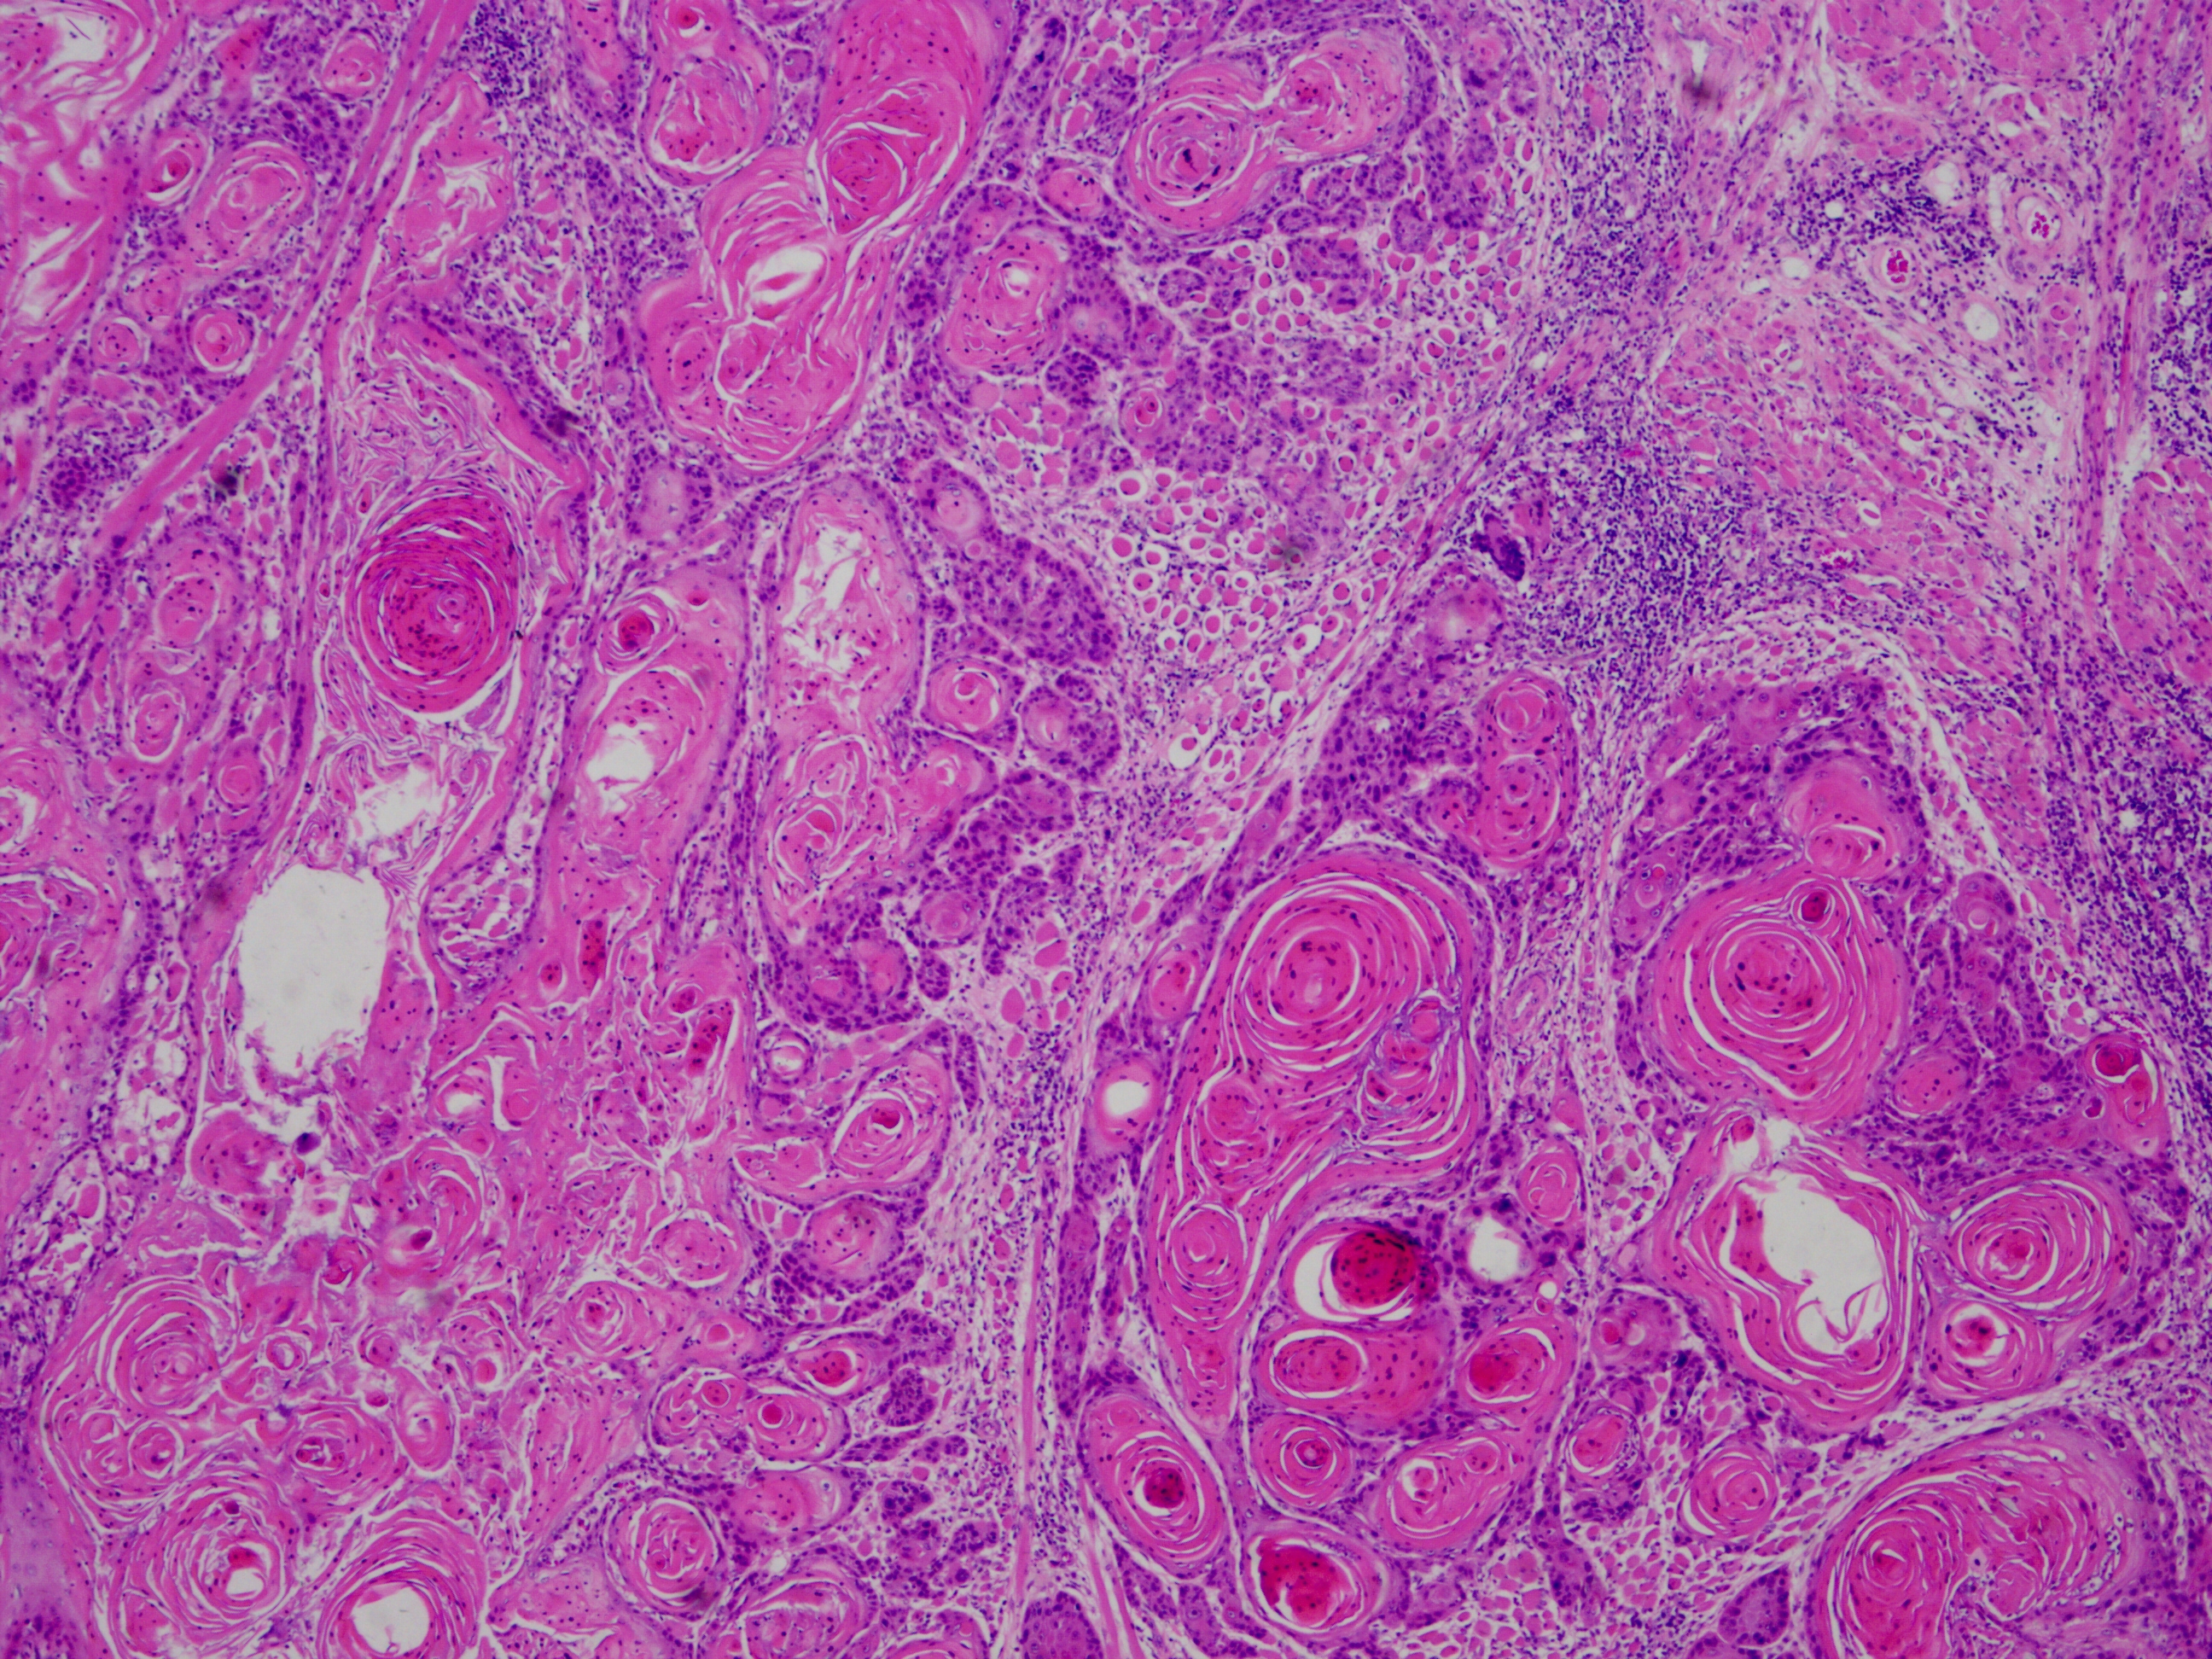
Image 1: H&E stain, 4x objective.
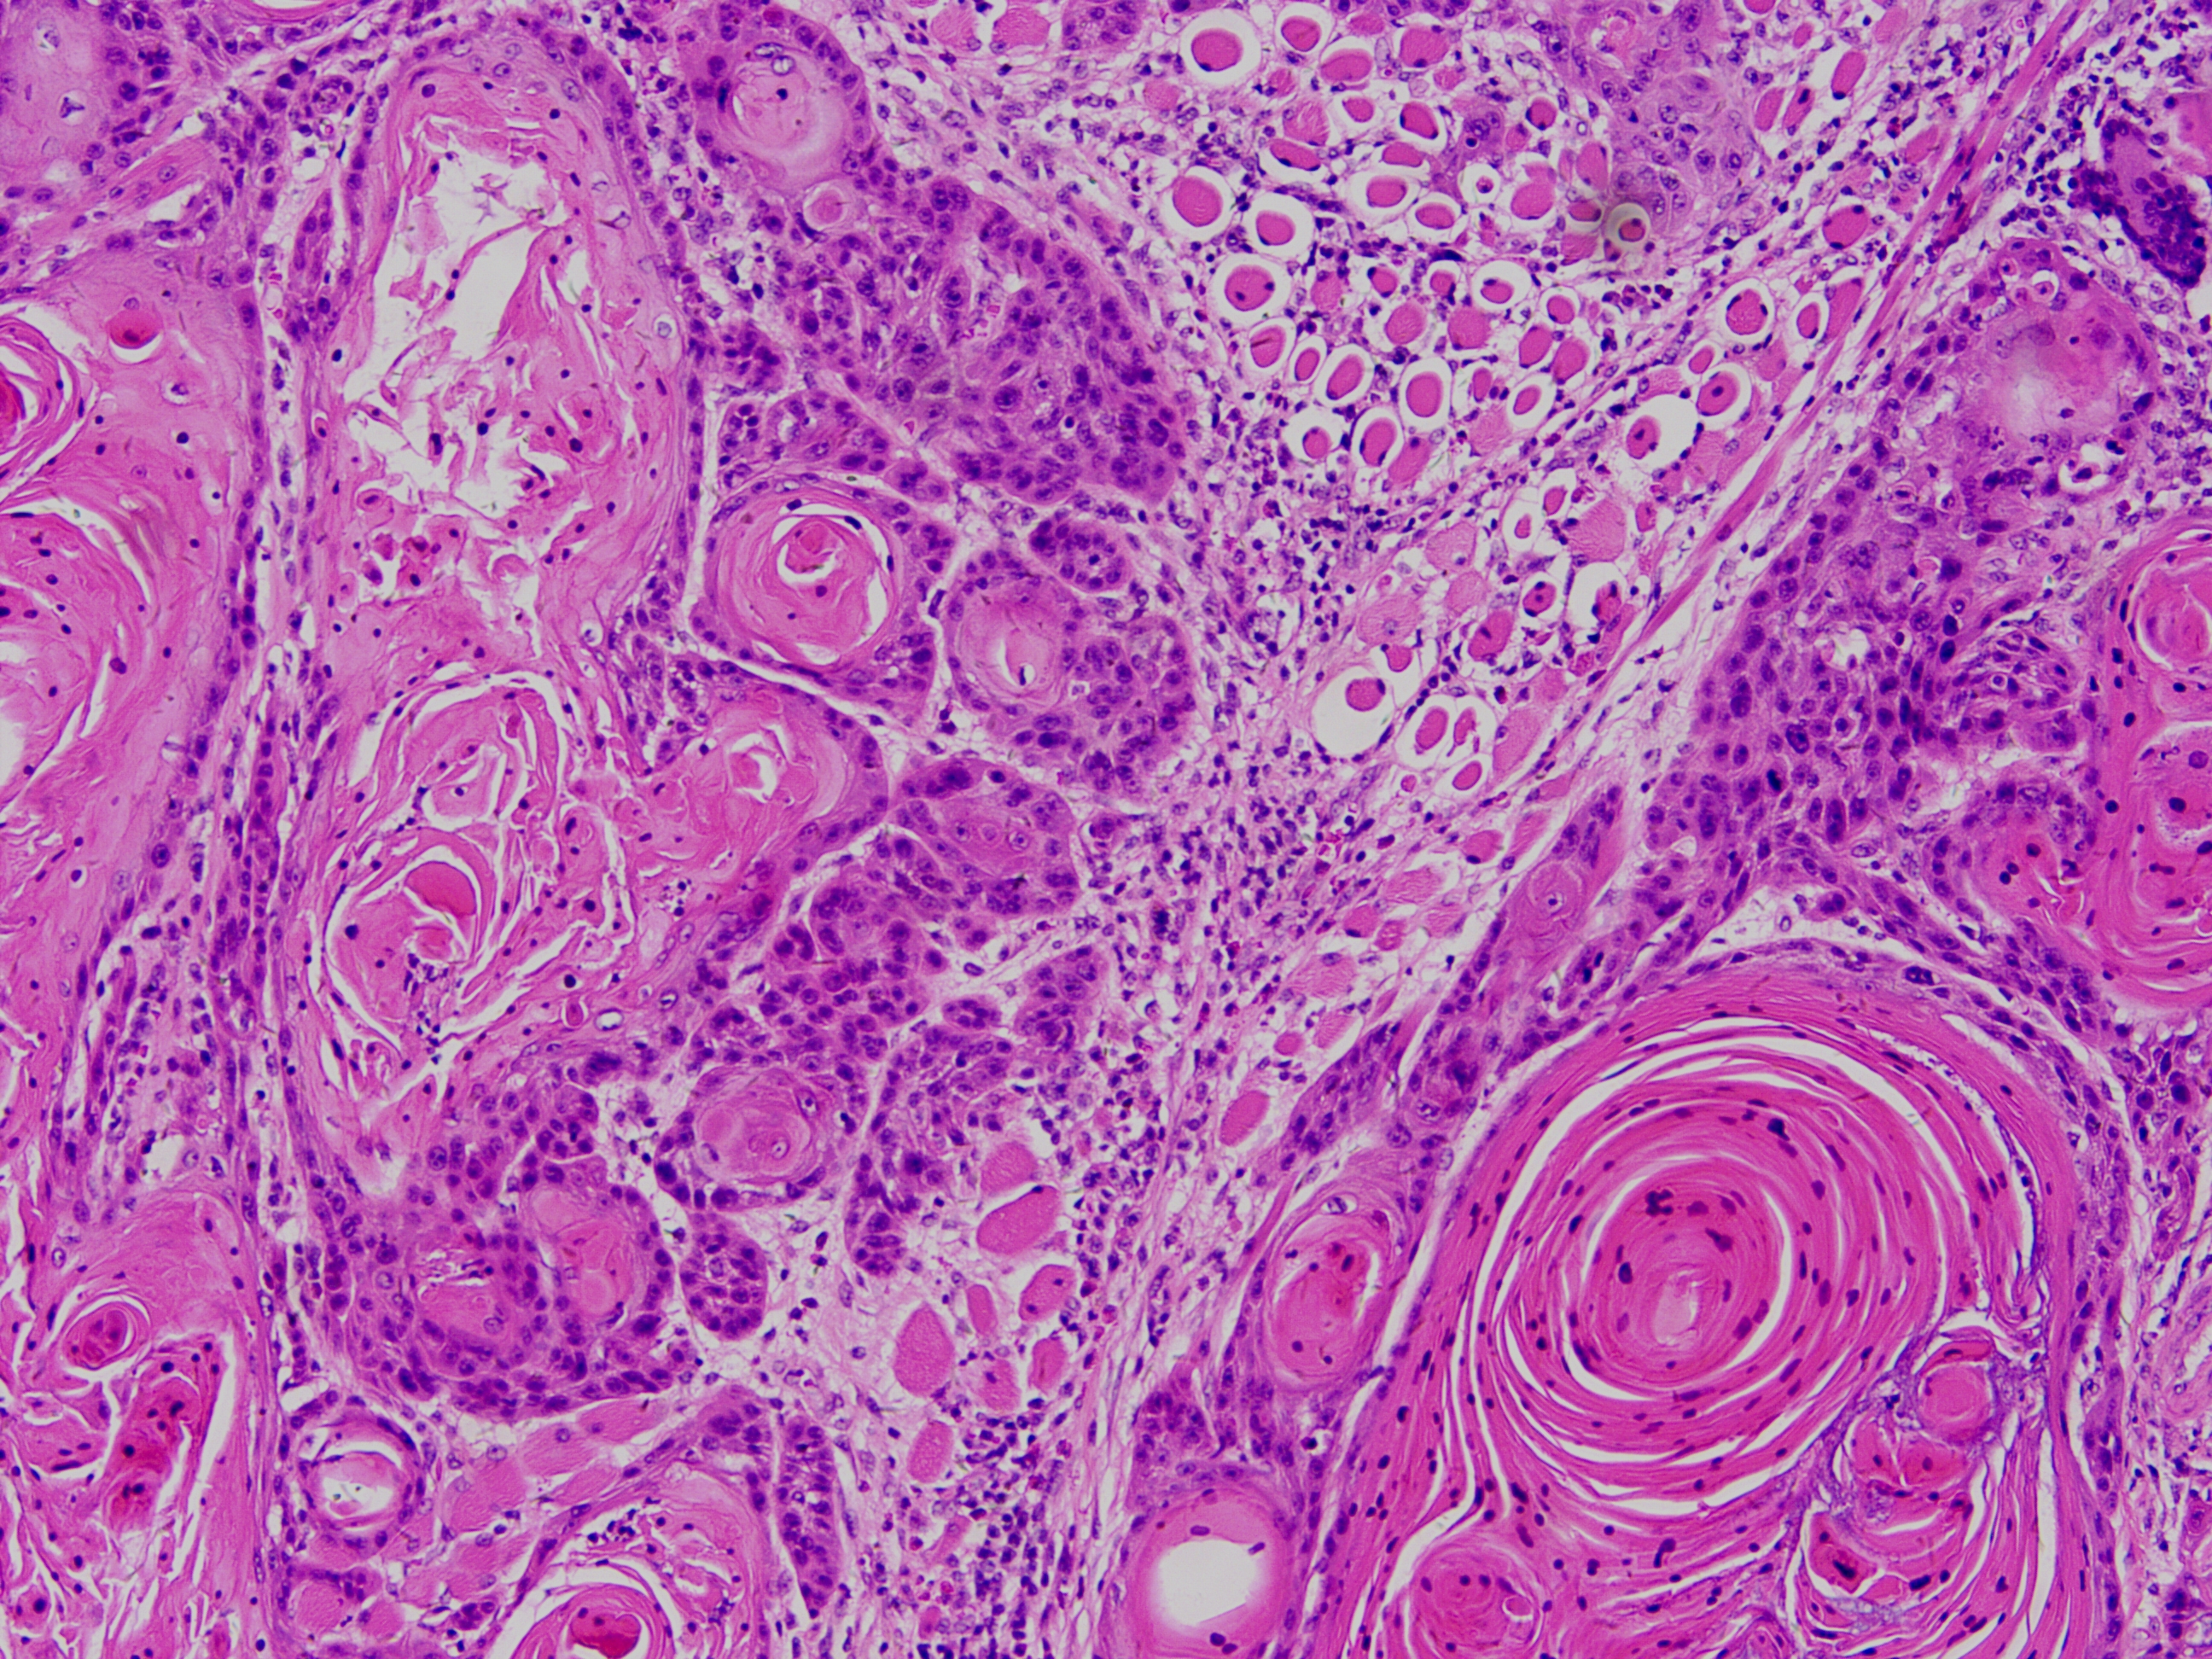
Image 2: H&E stain, 10x objective.
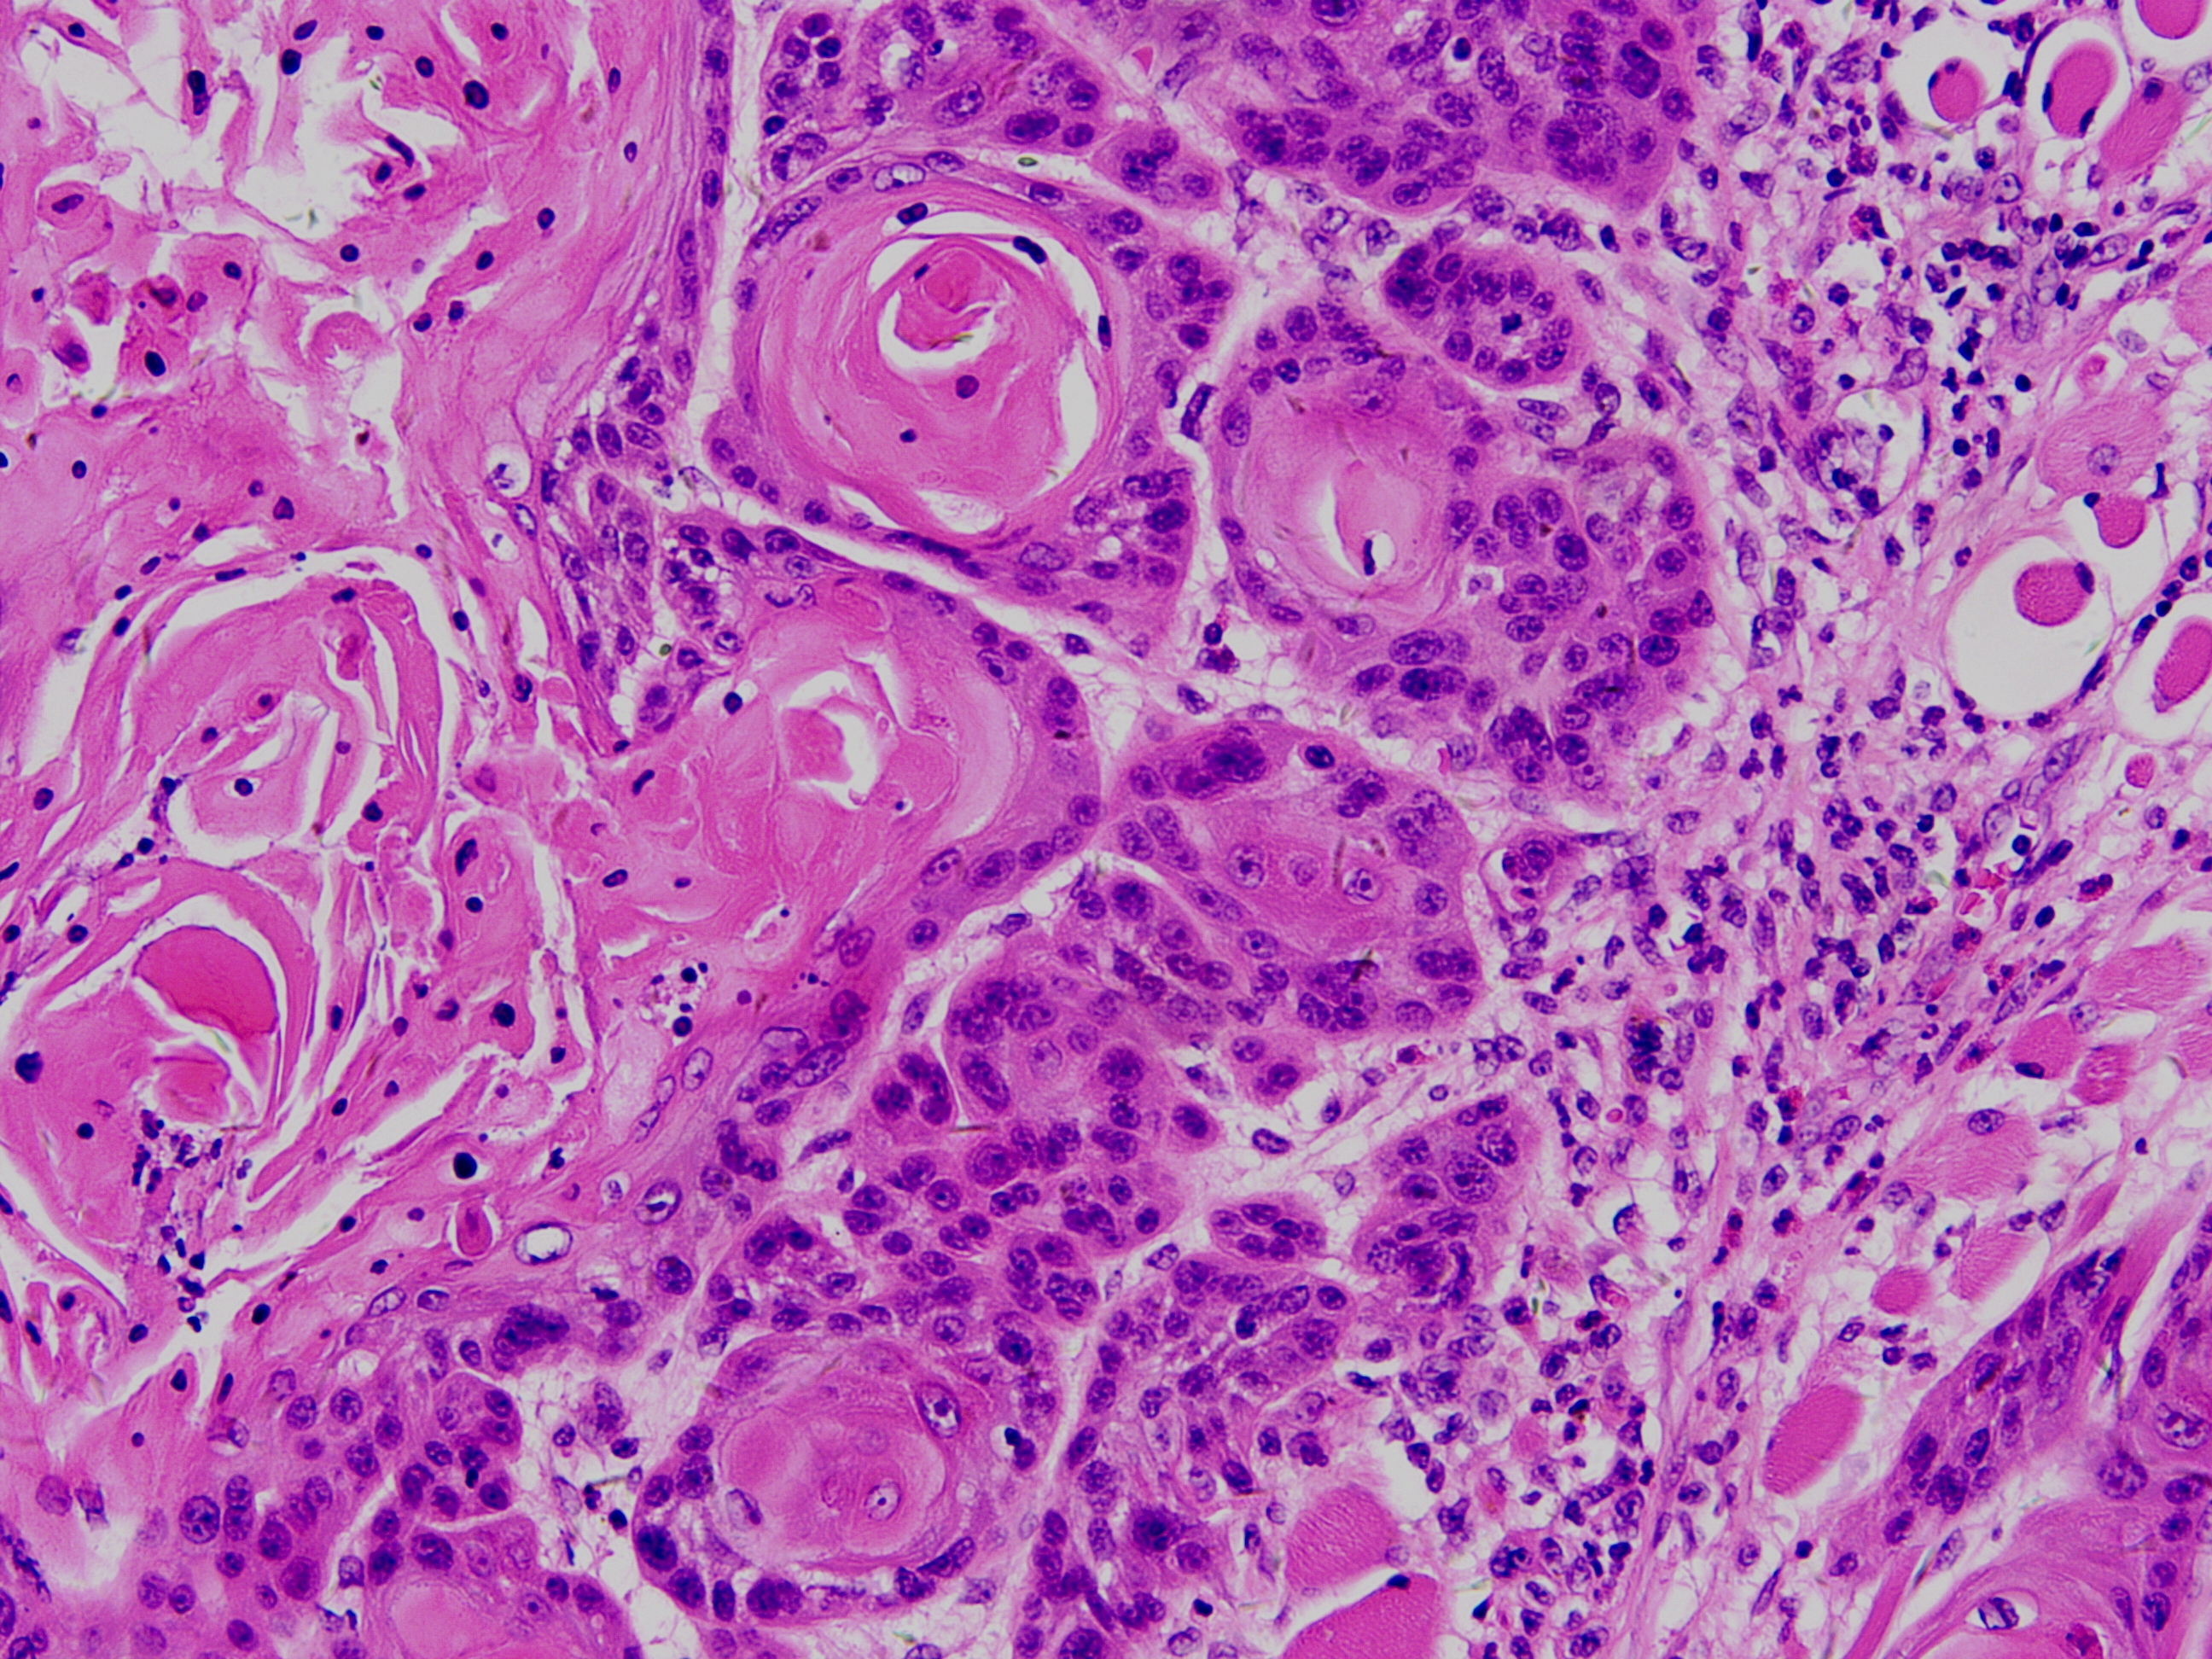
Image 3: H&E stain, 20x objective.
Hematoxylin and eosin section from the tongue, with the central part of the tumor photographed through the microscope.
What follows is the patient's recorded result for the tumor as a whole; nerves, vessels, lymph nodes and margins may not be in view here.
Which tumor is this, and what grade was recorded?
Squamous cell carcinoma, moderately differentiated.
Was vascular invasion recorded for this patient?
No, none was recorded.
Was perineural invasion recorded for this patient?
No, none was recorded.
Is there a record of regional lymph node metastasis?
No.
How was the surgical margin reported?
Clear of tumor.